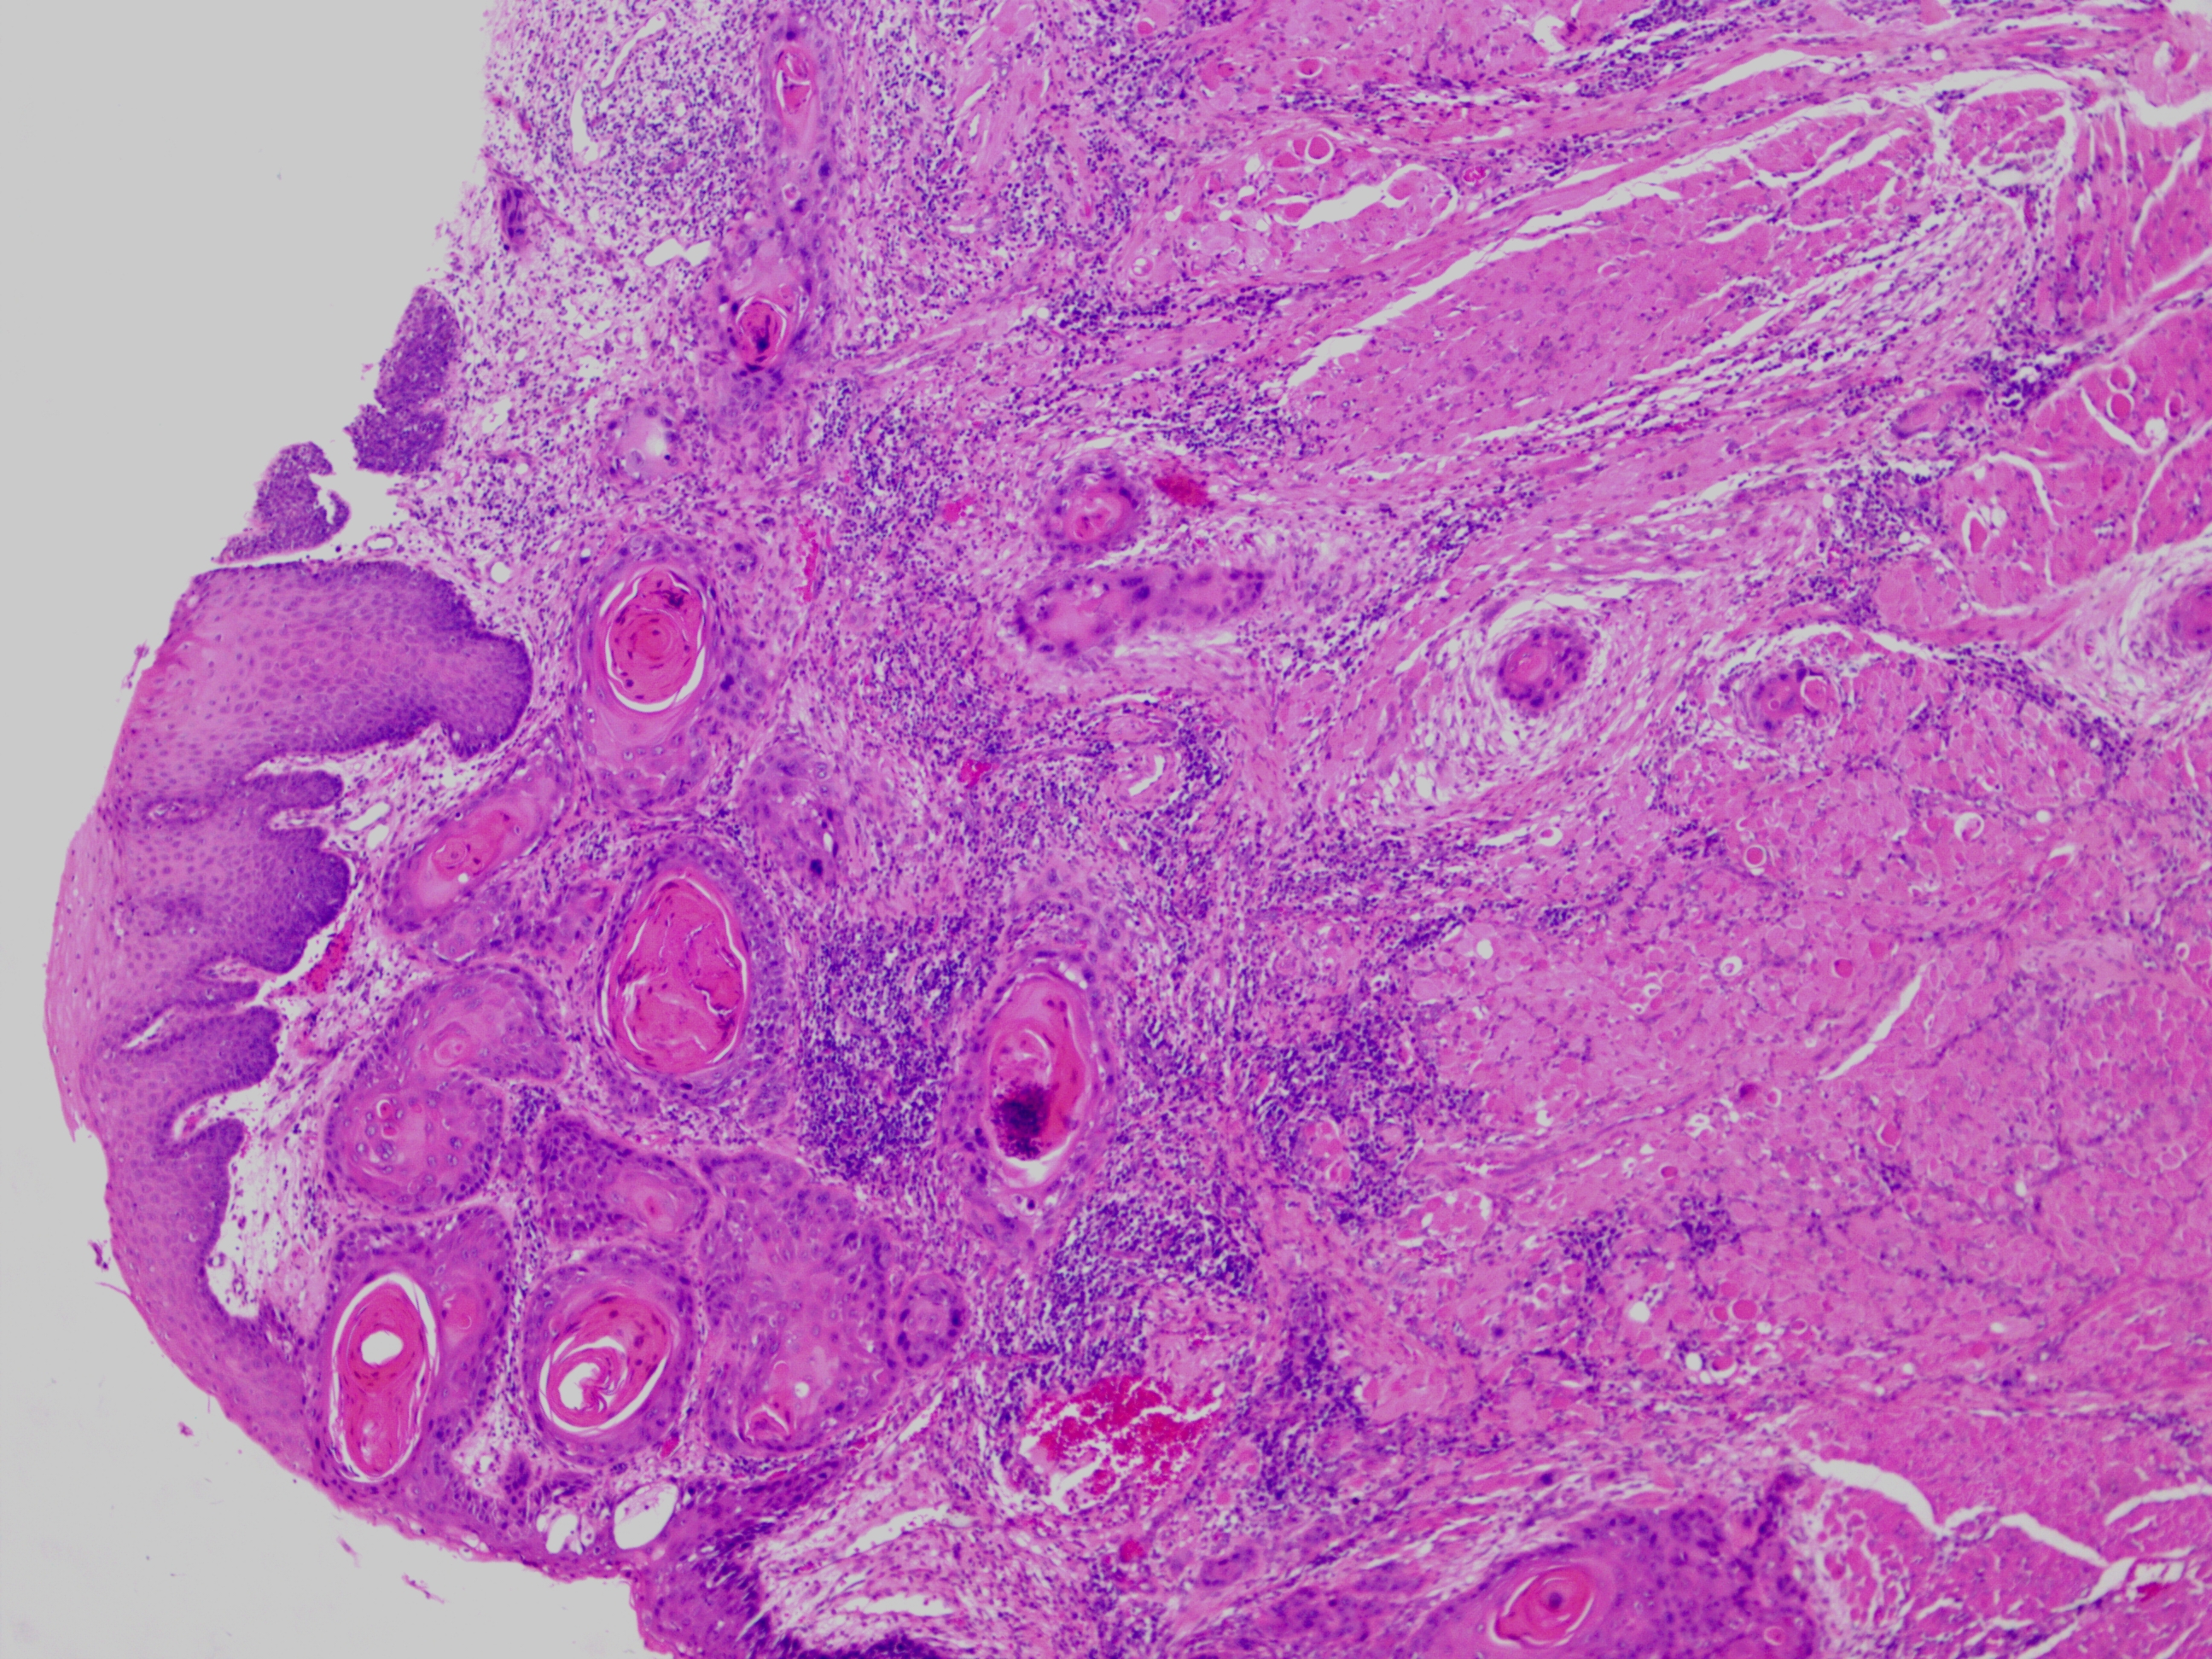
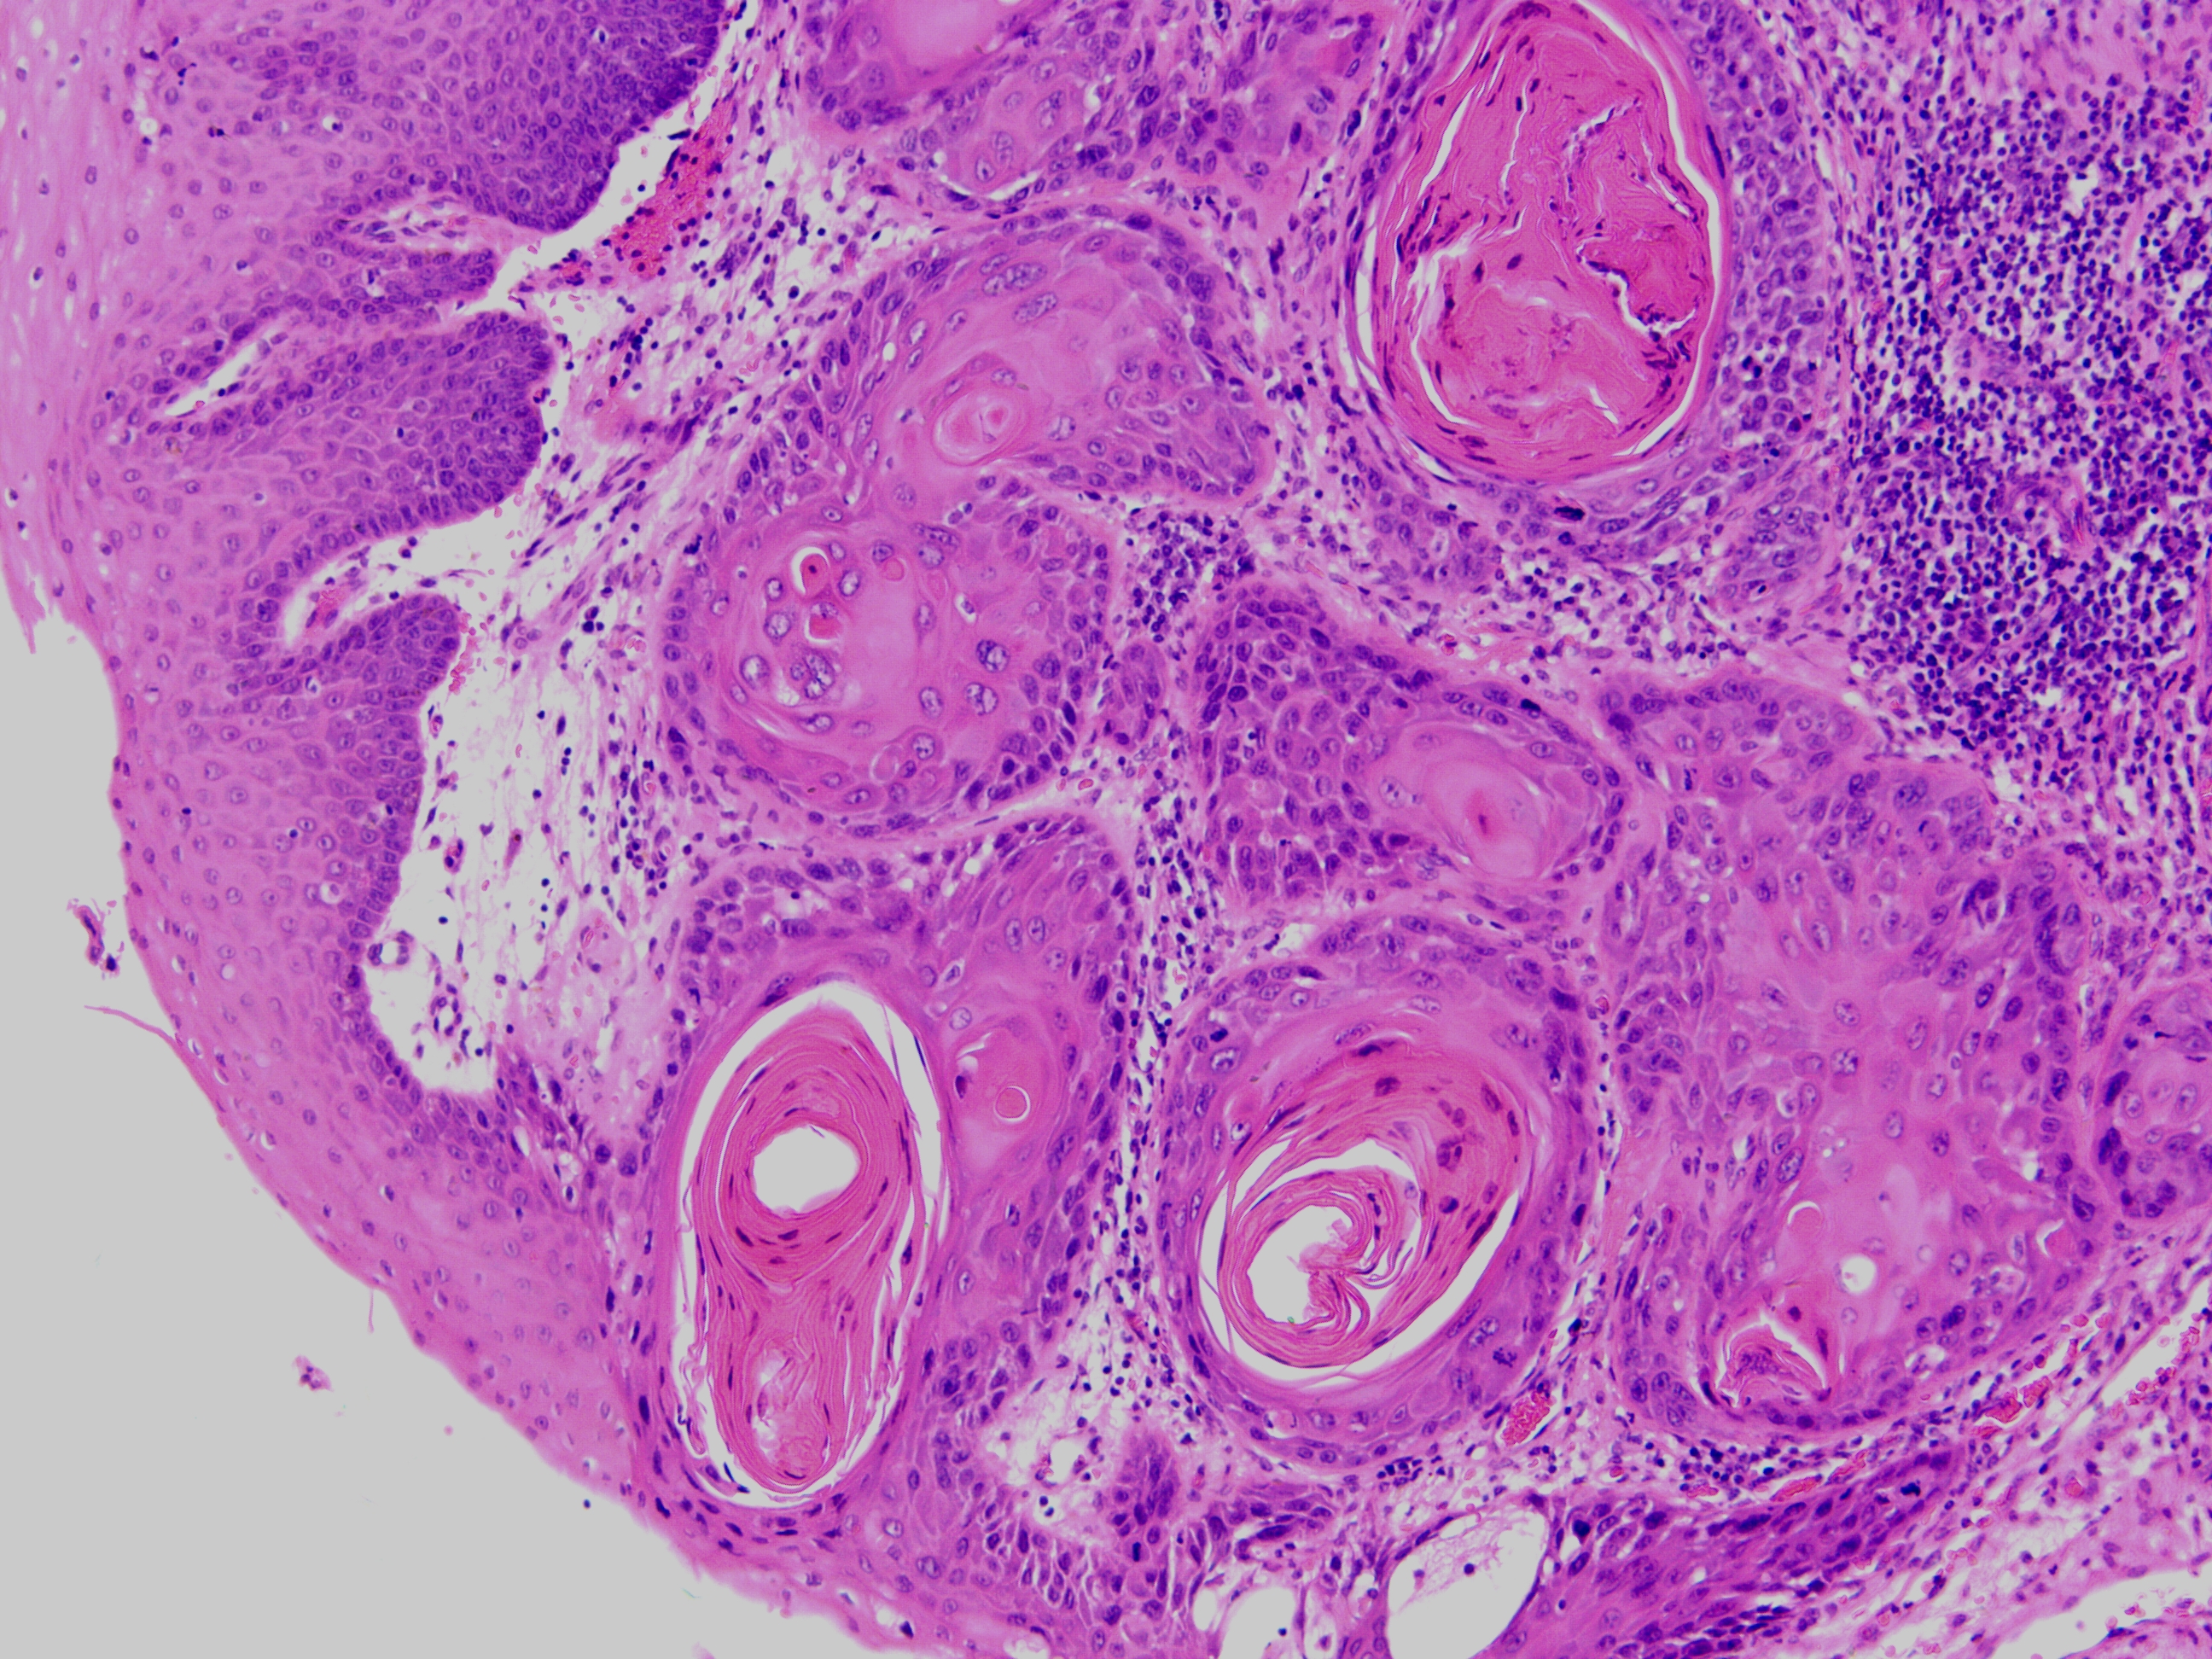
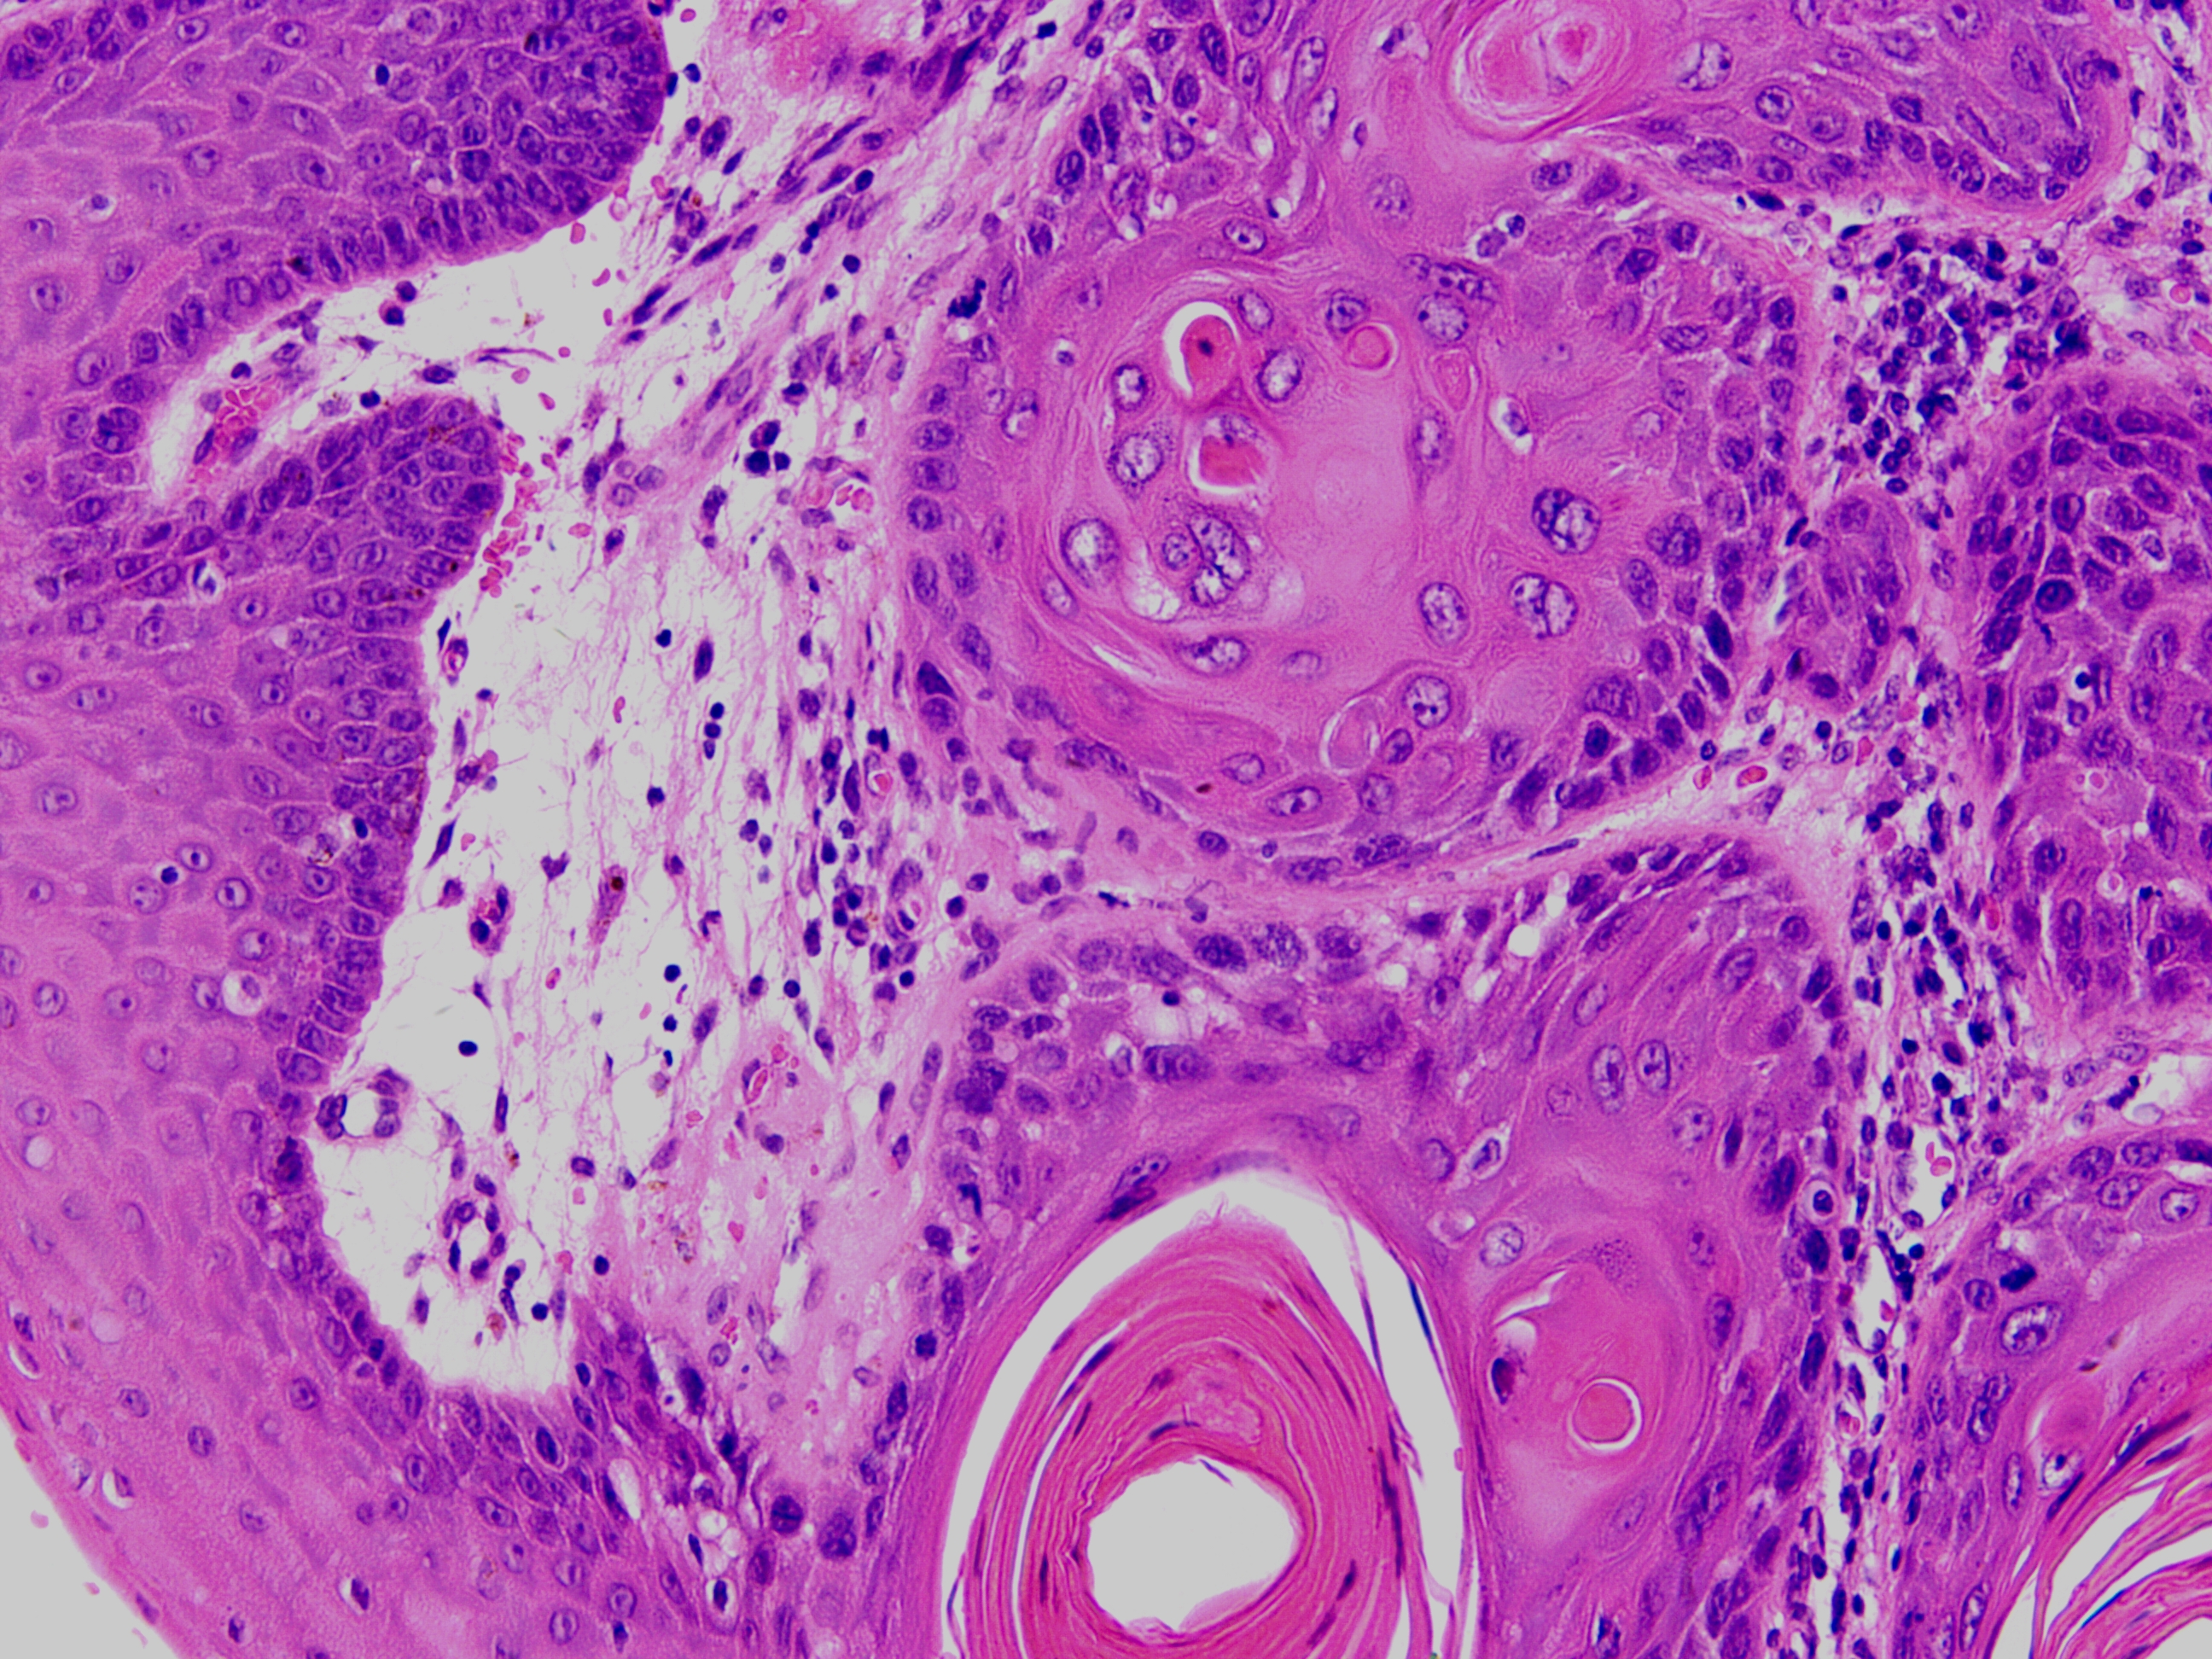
Light microscopy, hematoxylin and eosin stain, tissue from the tongue. In view is the lesion using 4x, 10x and 20x objectives, in that order.
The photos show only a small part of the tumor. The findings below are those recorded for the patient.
{"diagnosis": "oral squamous cell carcinoma", "differentiation": "well differentiated", "recorded_in_chart": {"perineural_invasion": false, "vascular_invasion": false, "lymph_node_metastasis": false, "surgical_margin": "negative"}}